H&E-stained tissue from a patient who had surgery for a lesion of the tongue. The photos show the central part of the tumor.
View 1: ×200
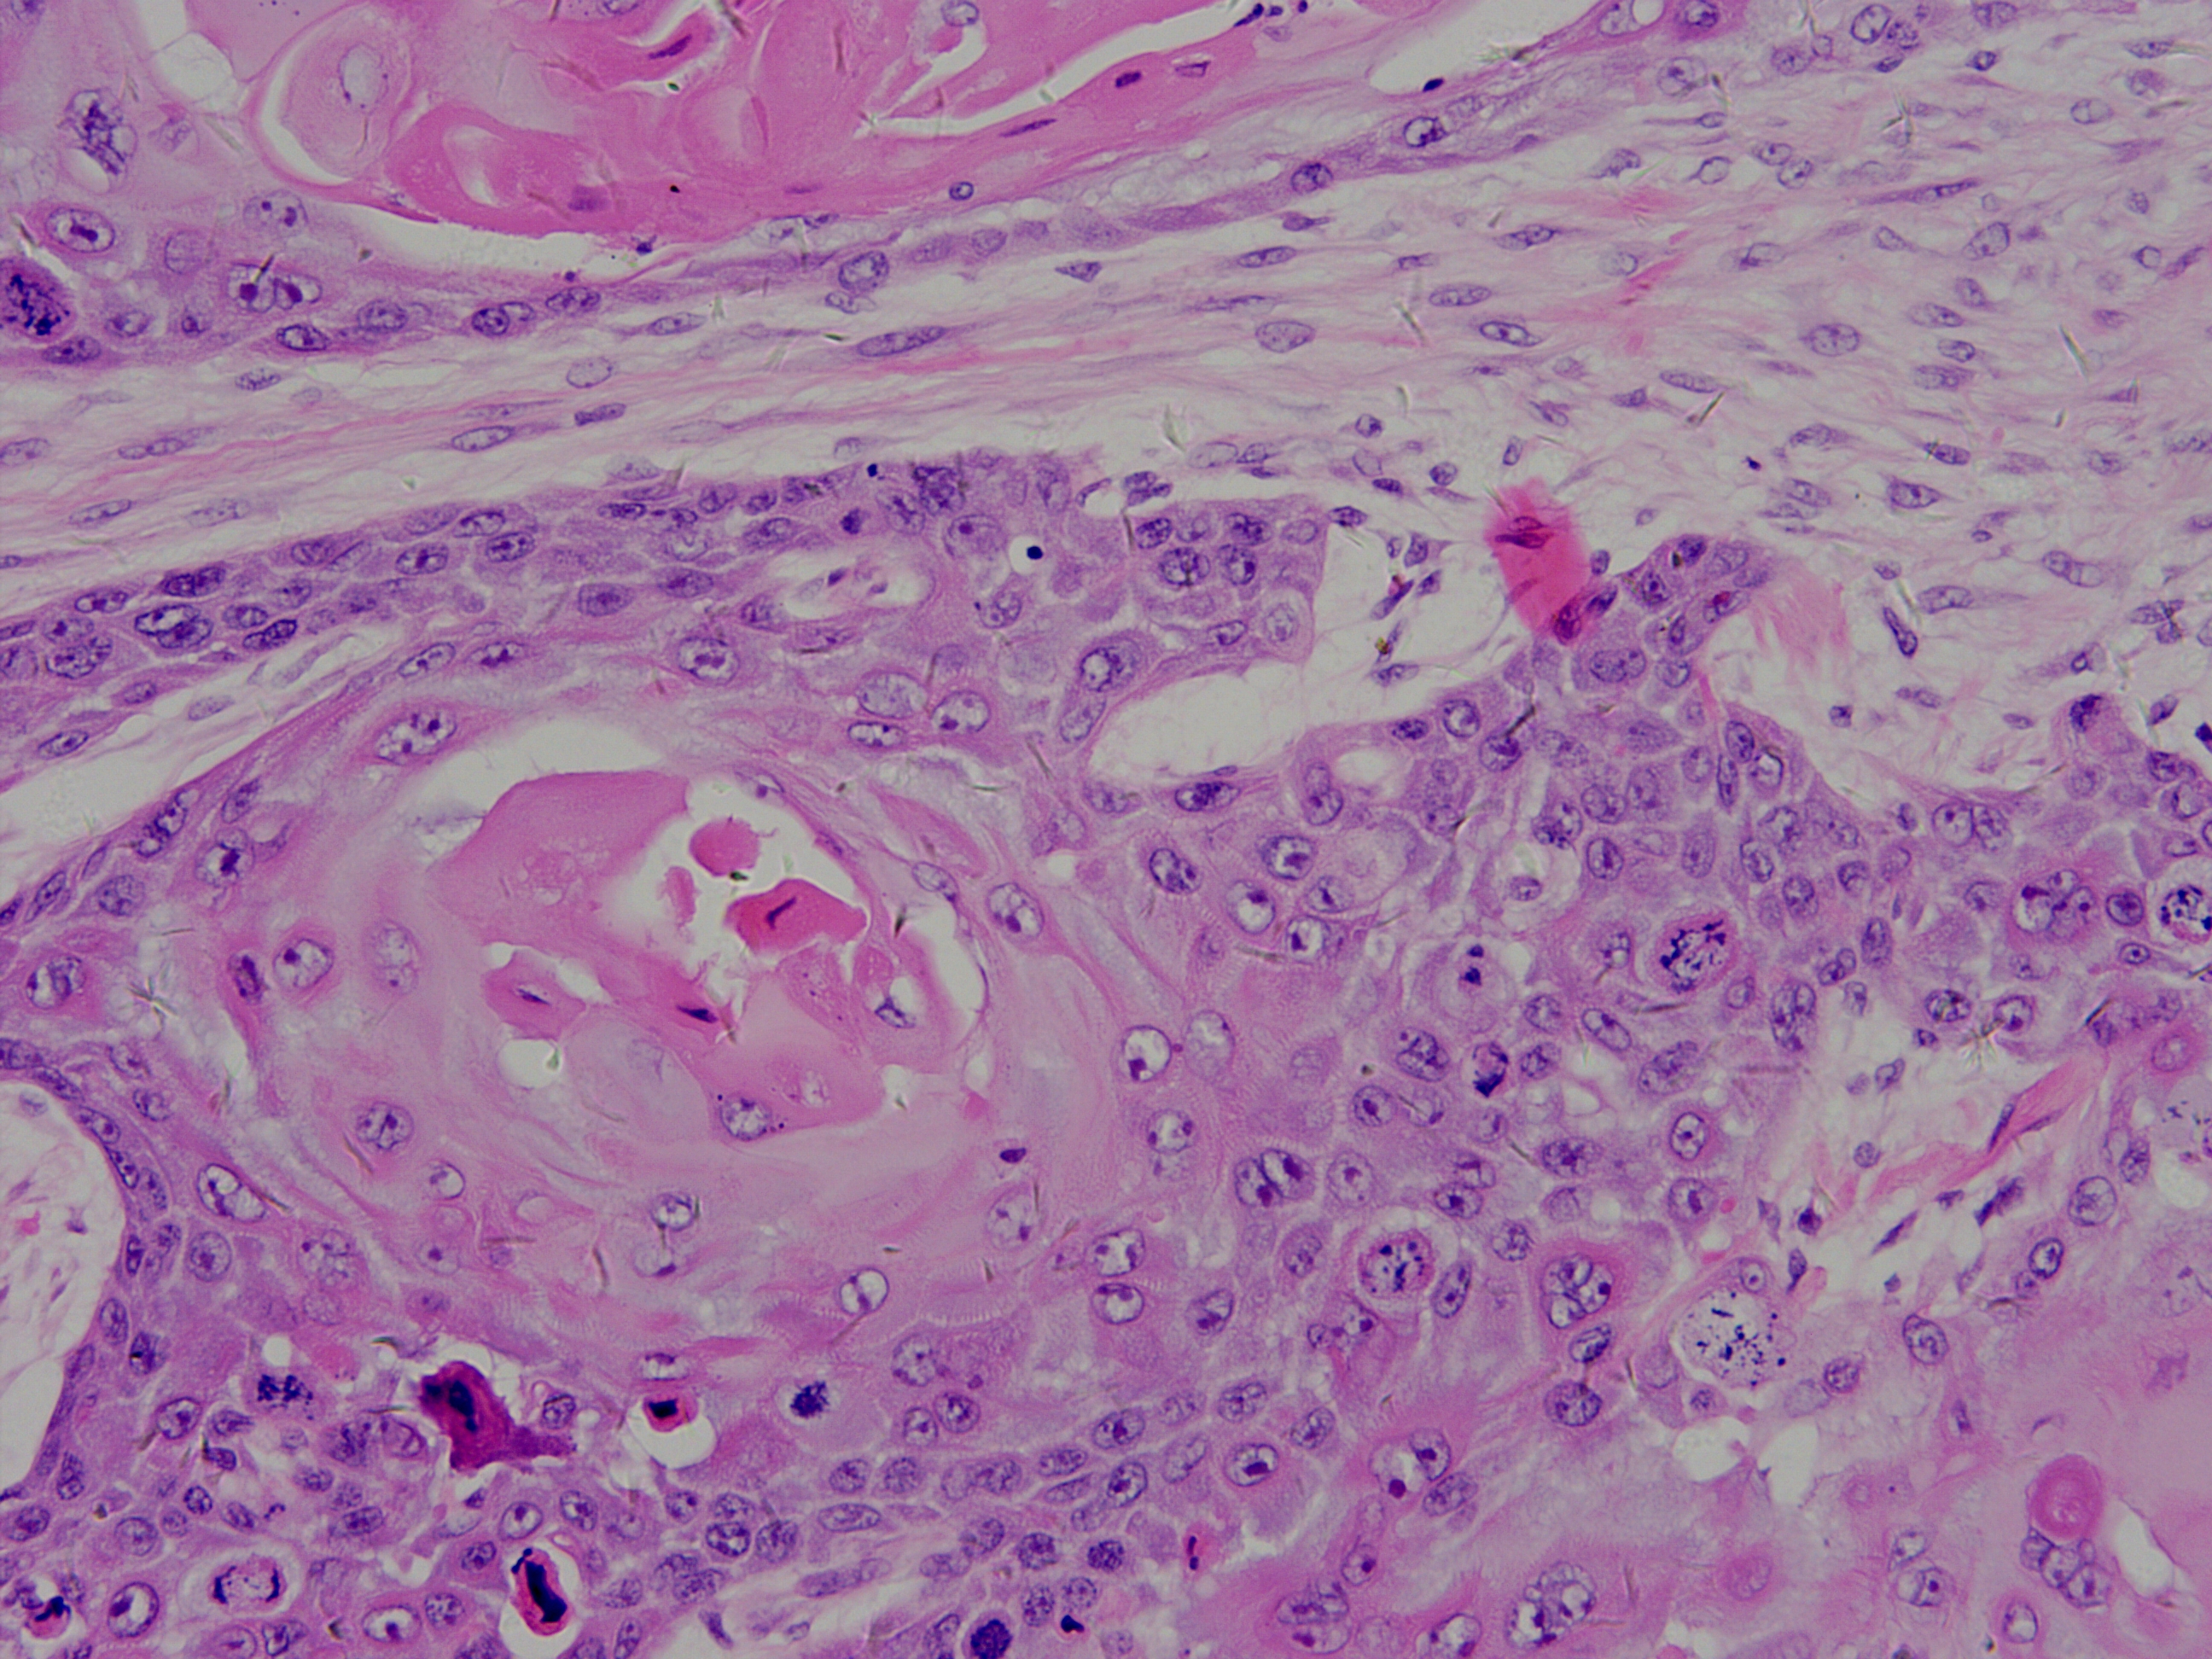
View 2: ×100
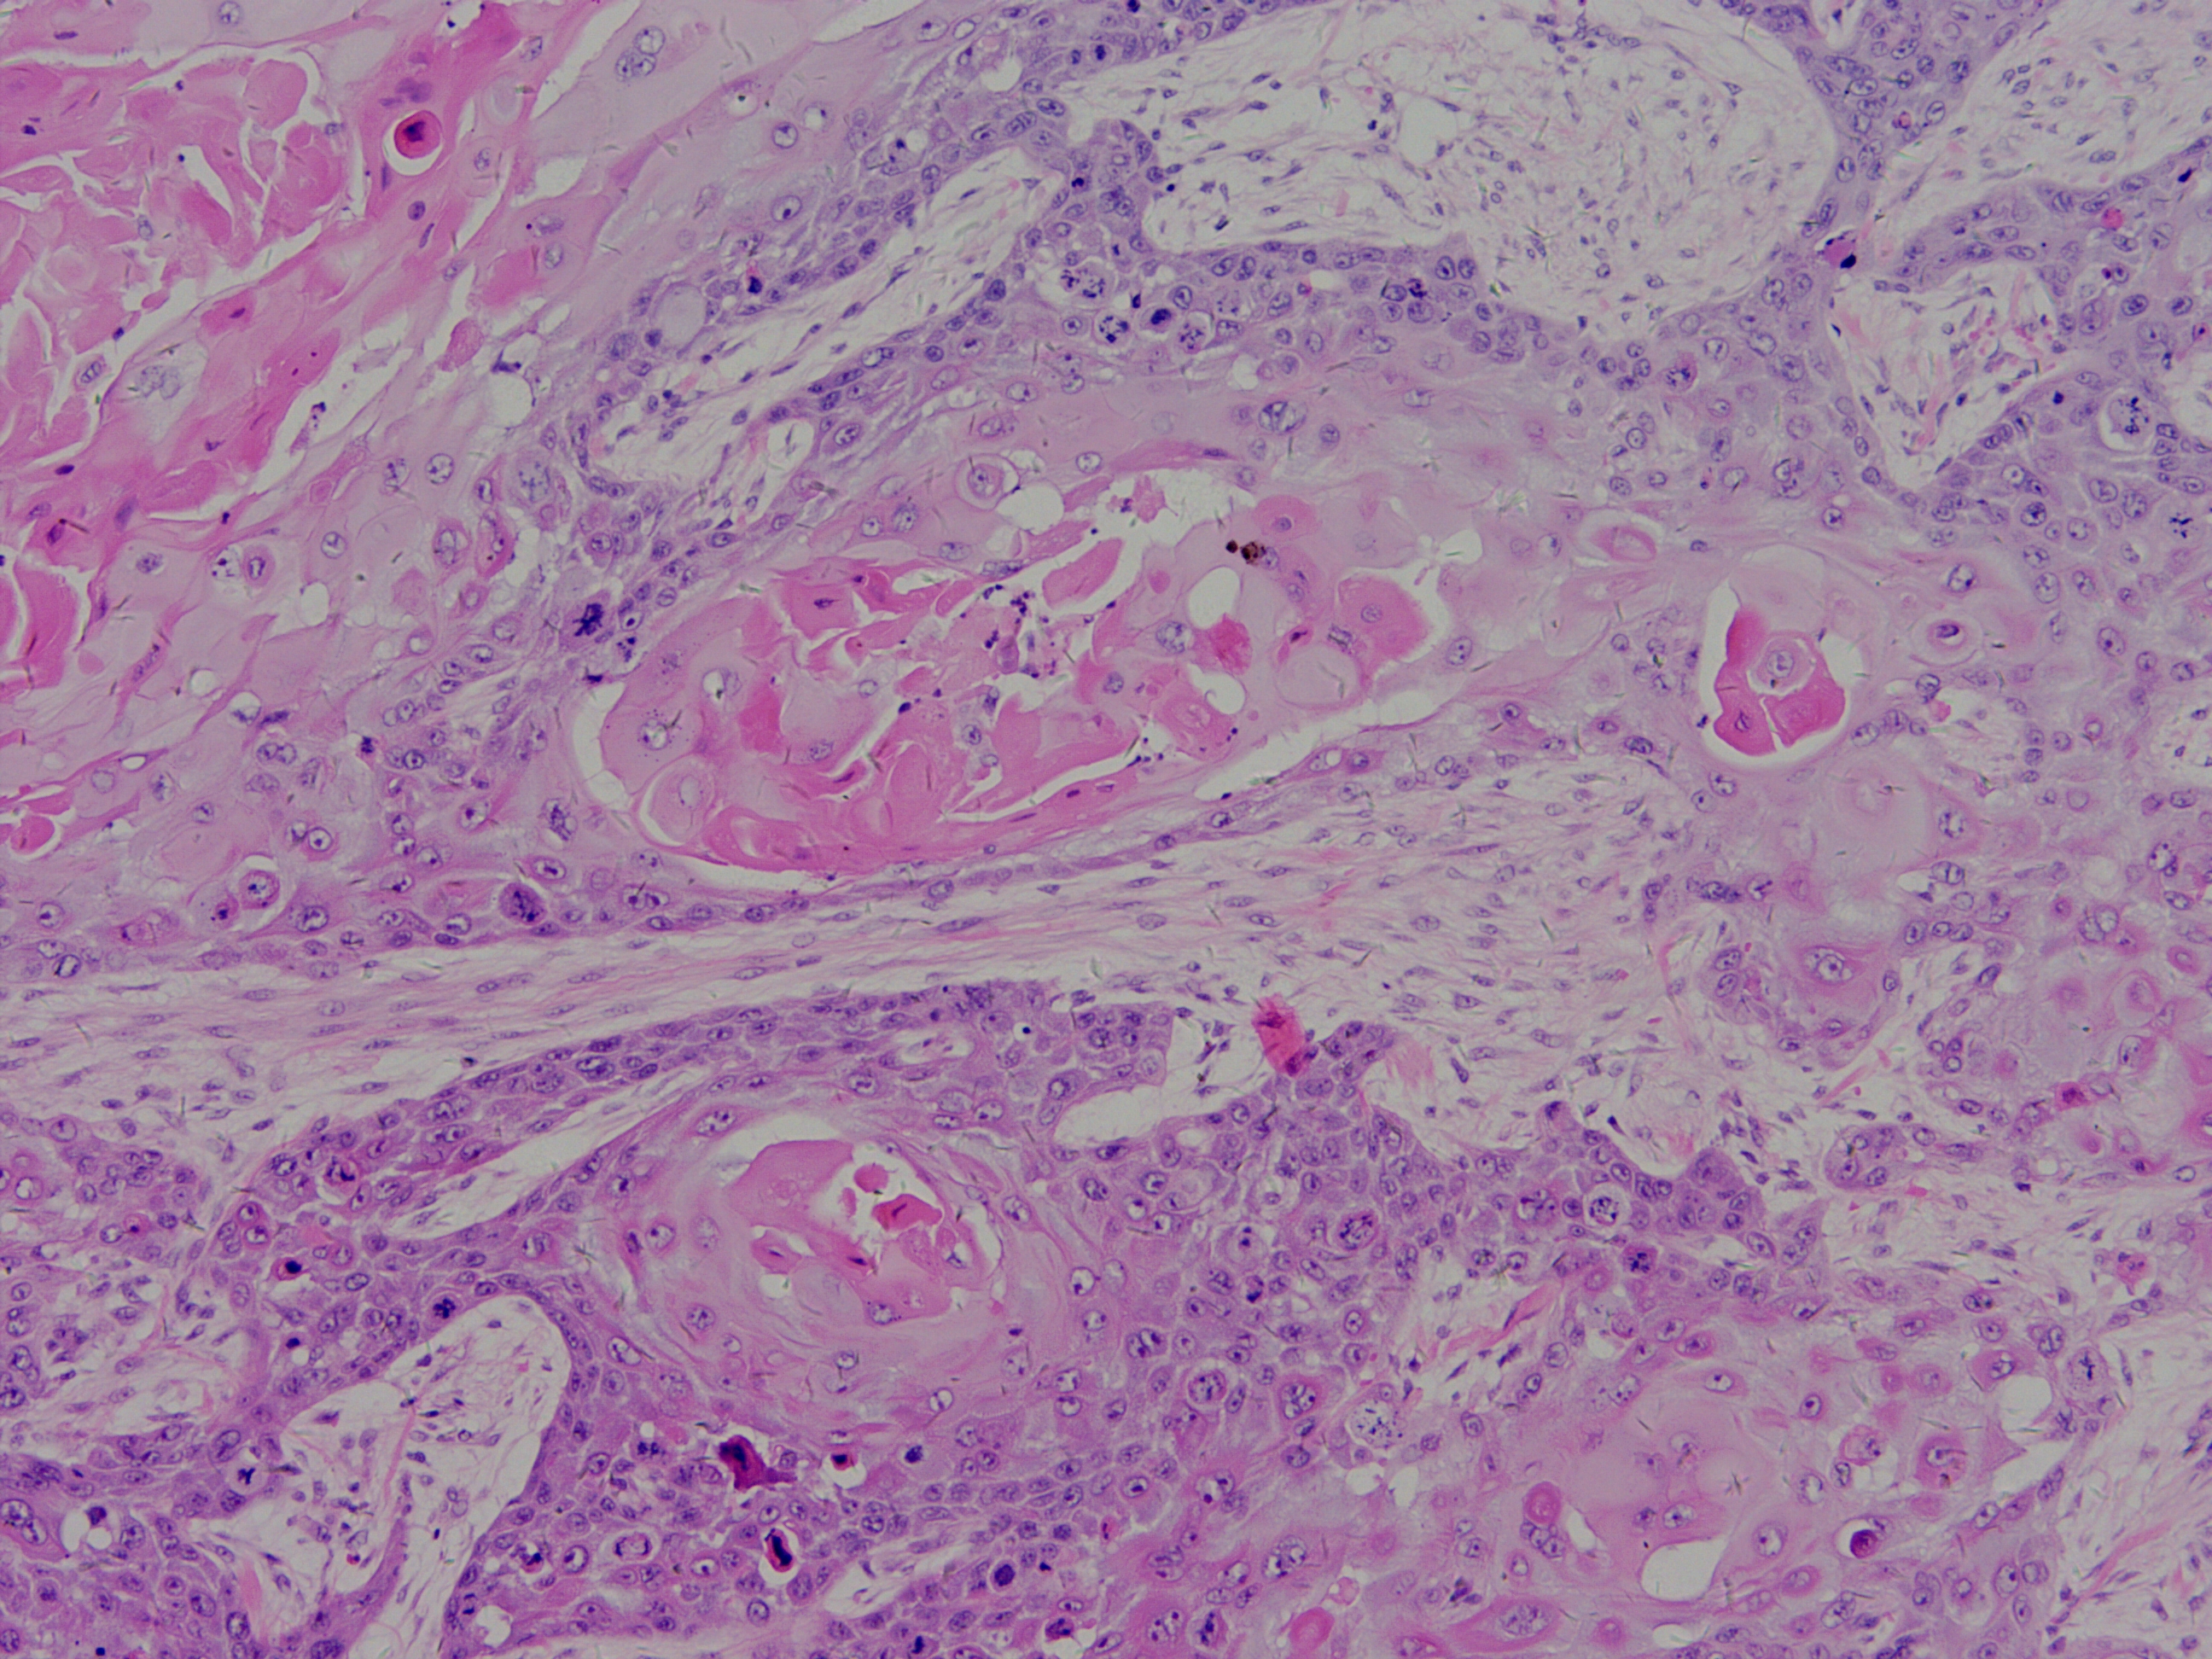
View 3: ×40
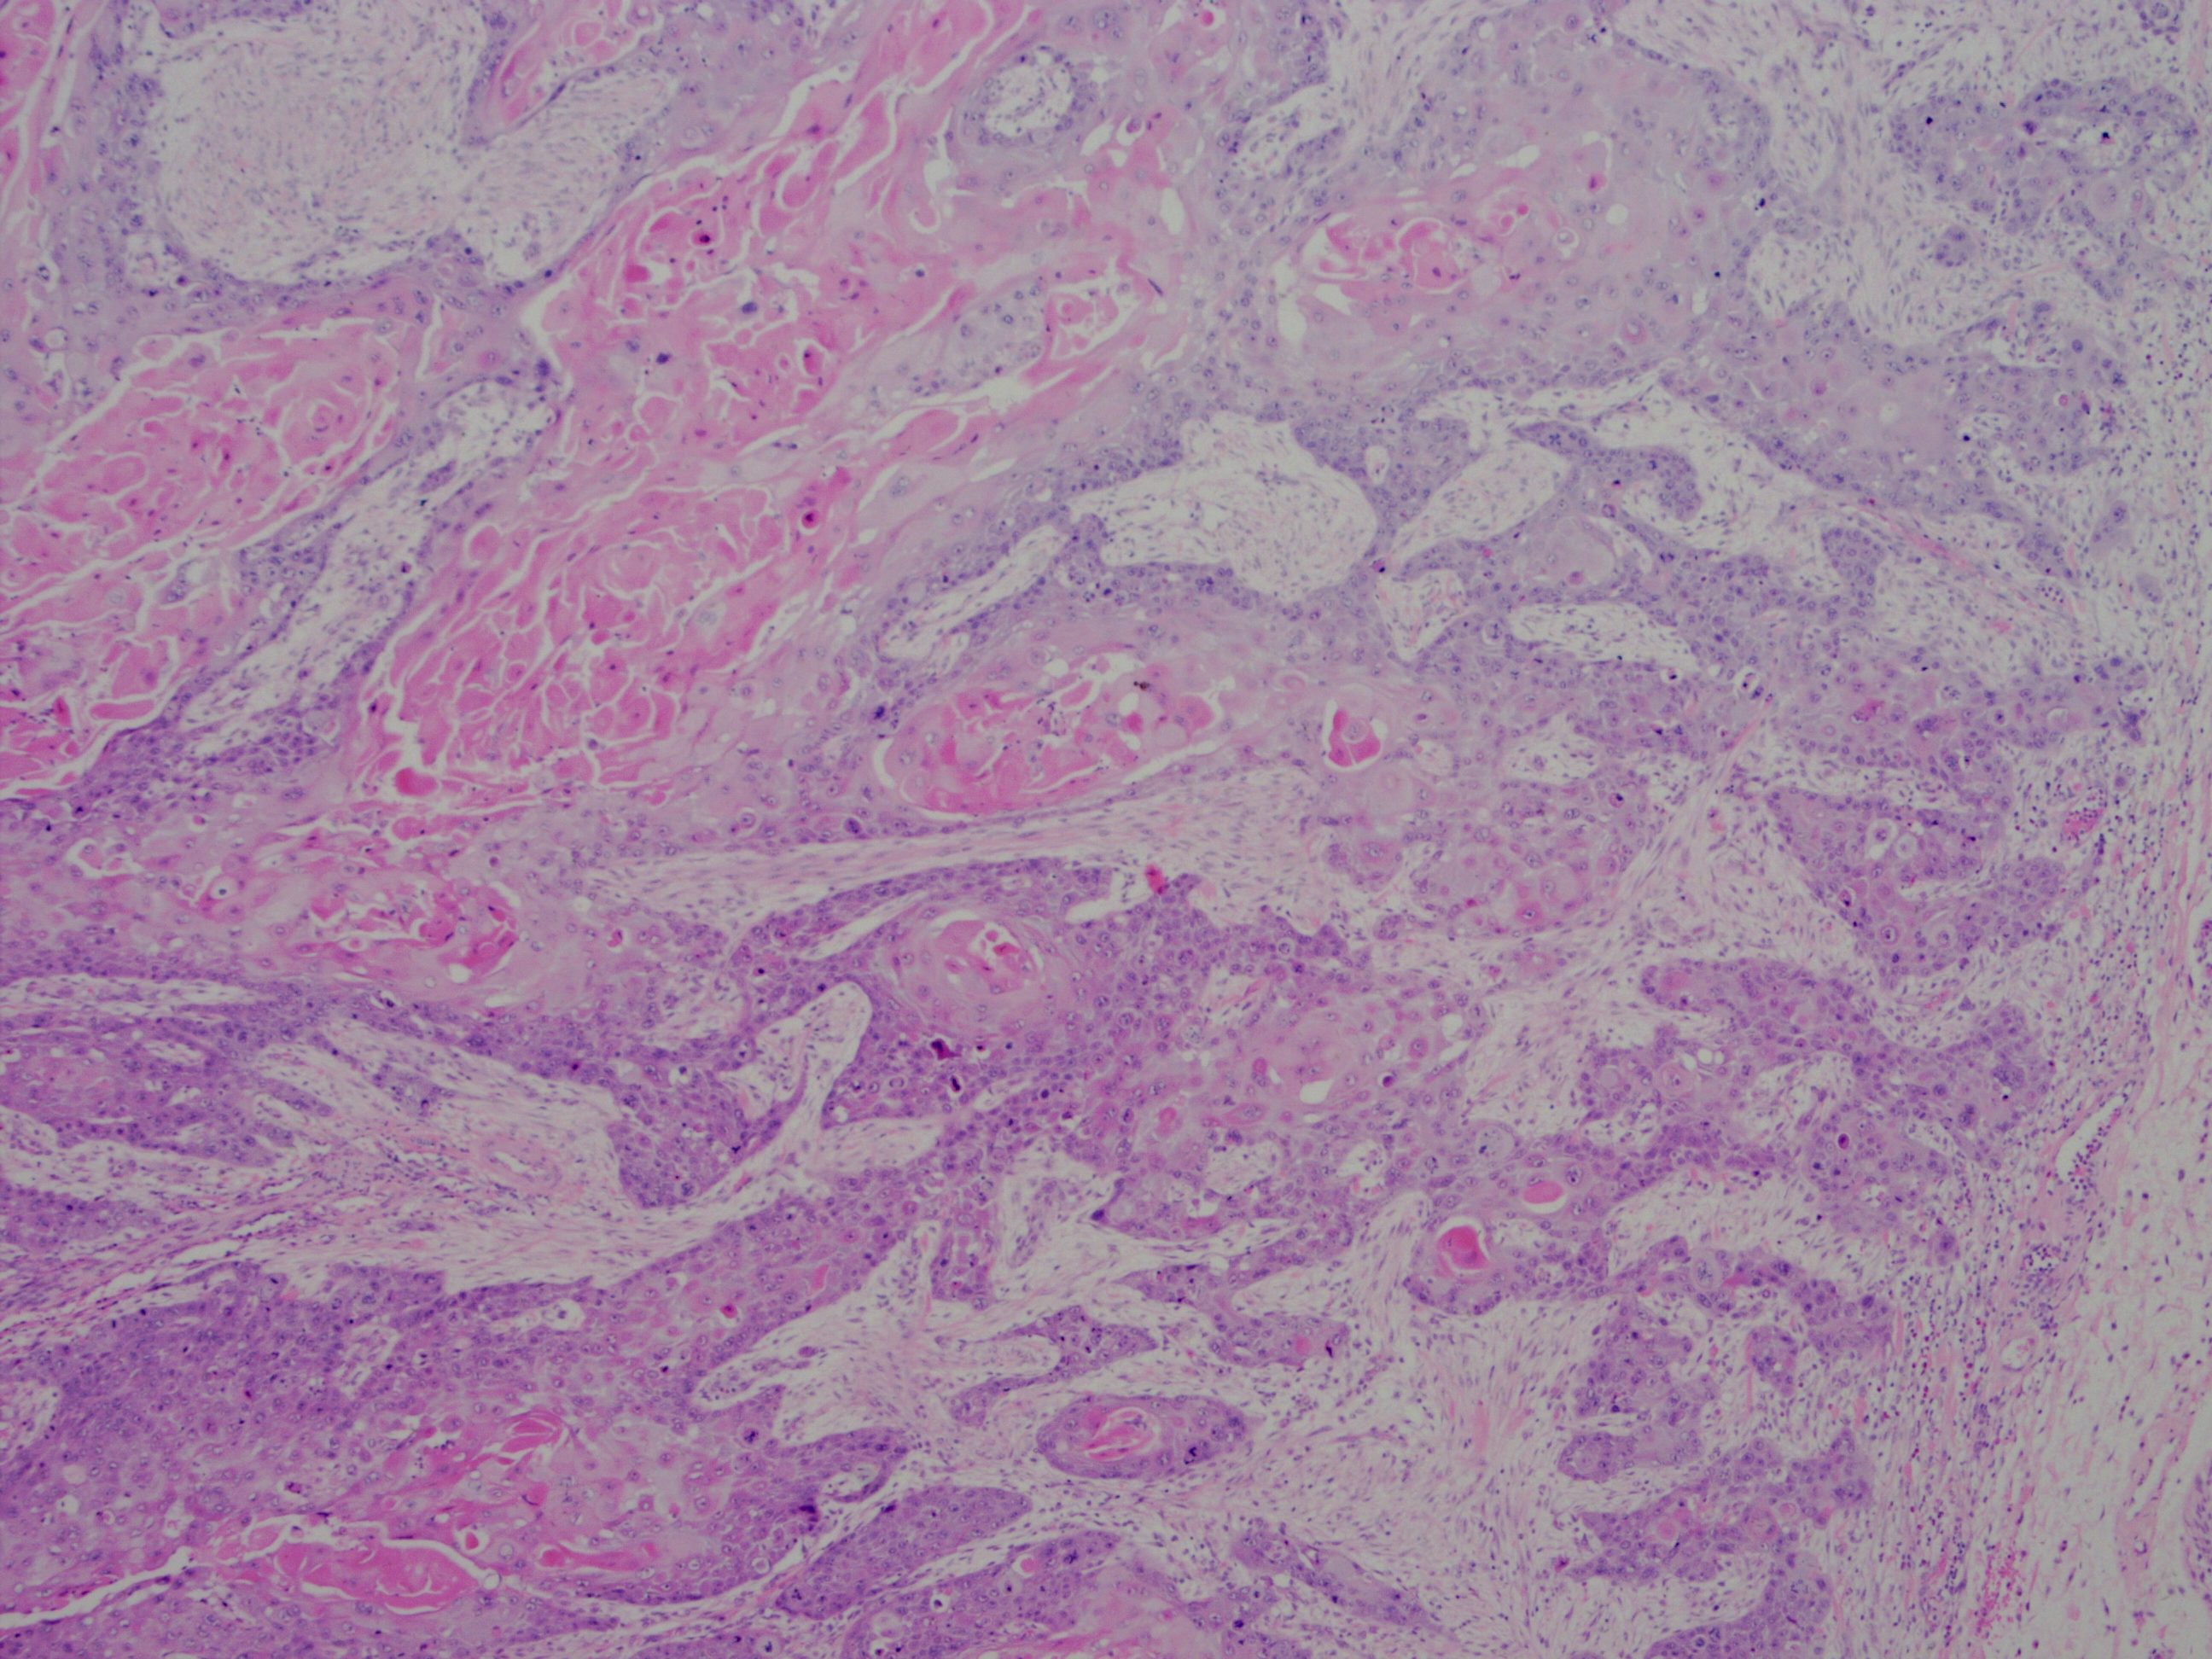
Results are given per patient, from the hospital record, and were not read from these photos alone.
The patient's tumor was reported as moderately differentiated squamous cell carcinoma of the tongue. The record notes regional lymph node metastasis. The record shows no perineural invasion or intravascular tumor emboli. The record gives the resection margin as clear of tumor.